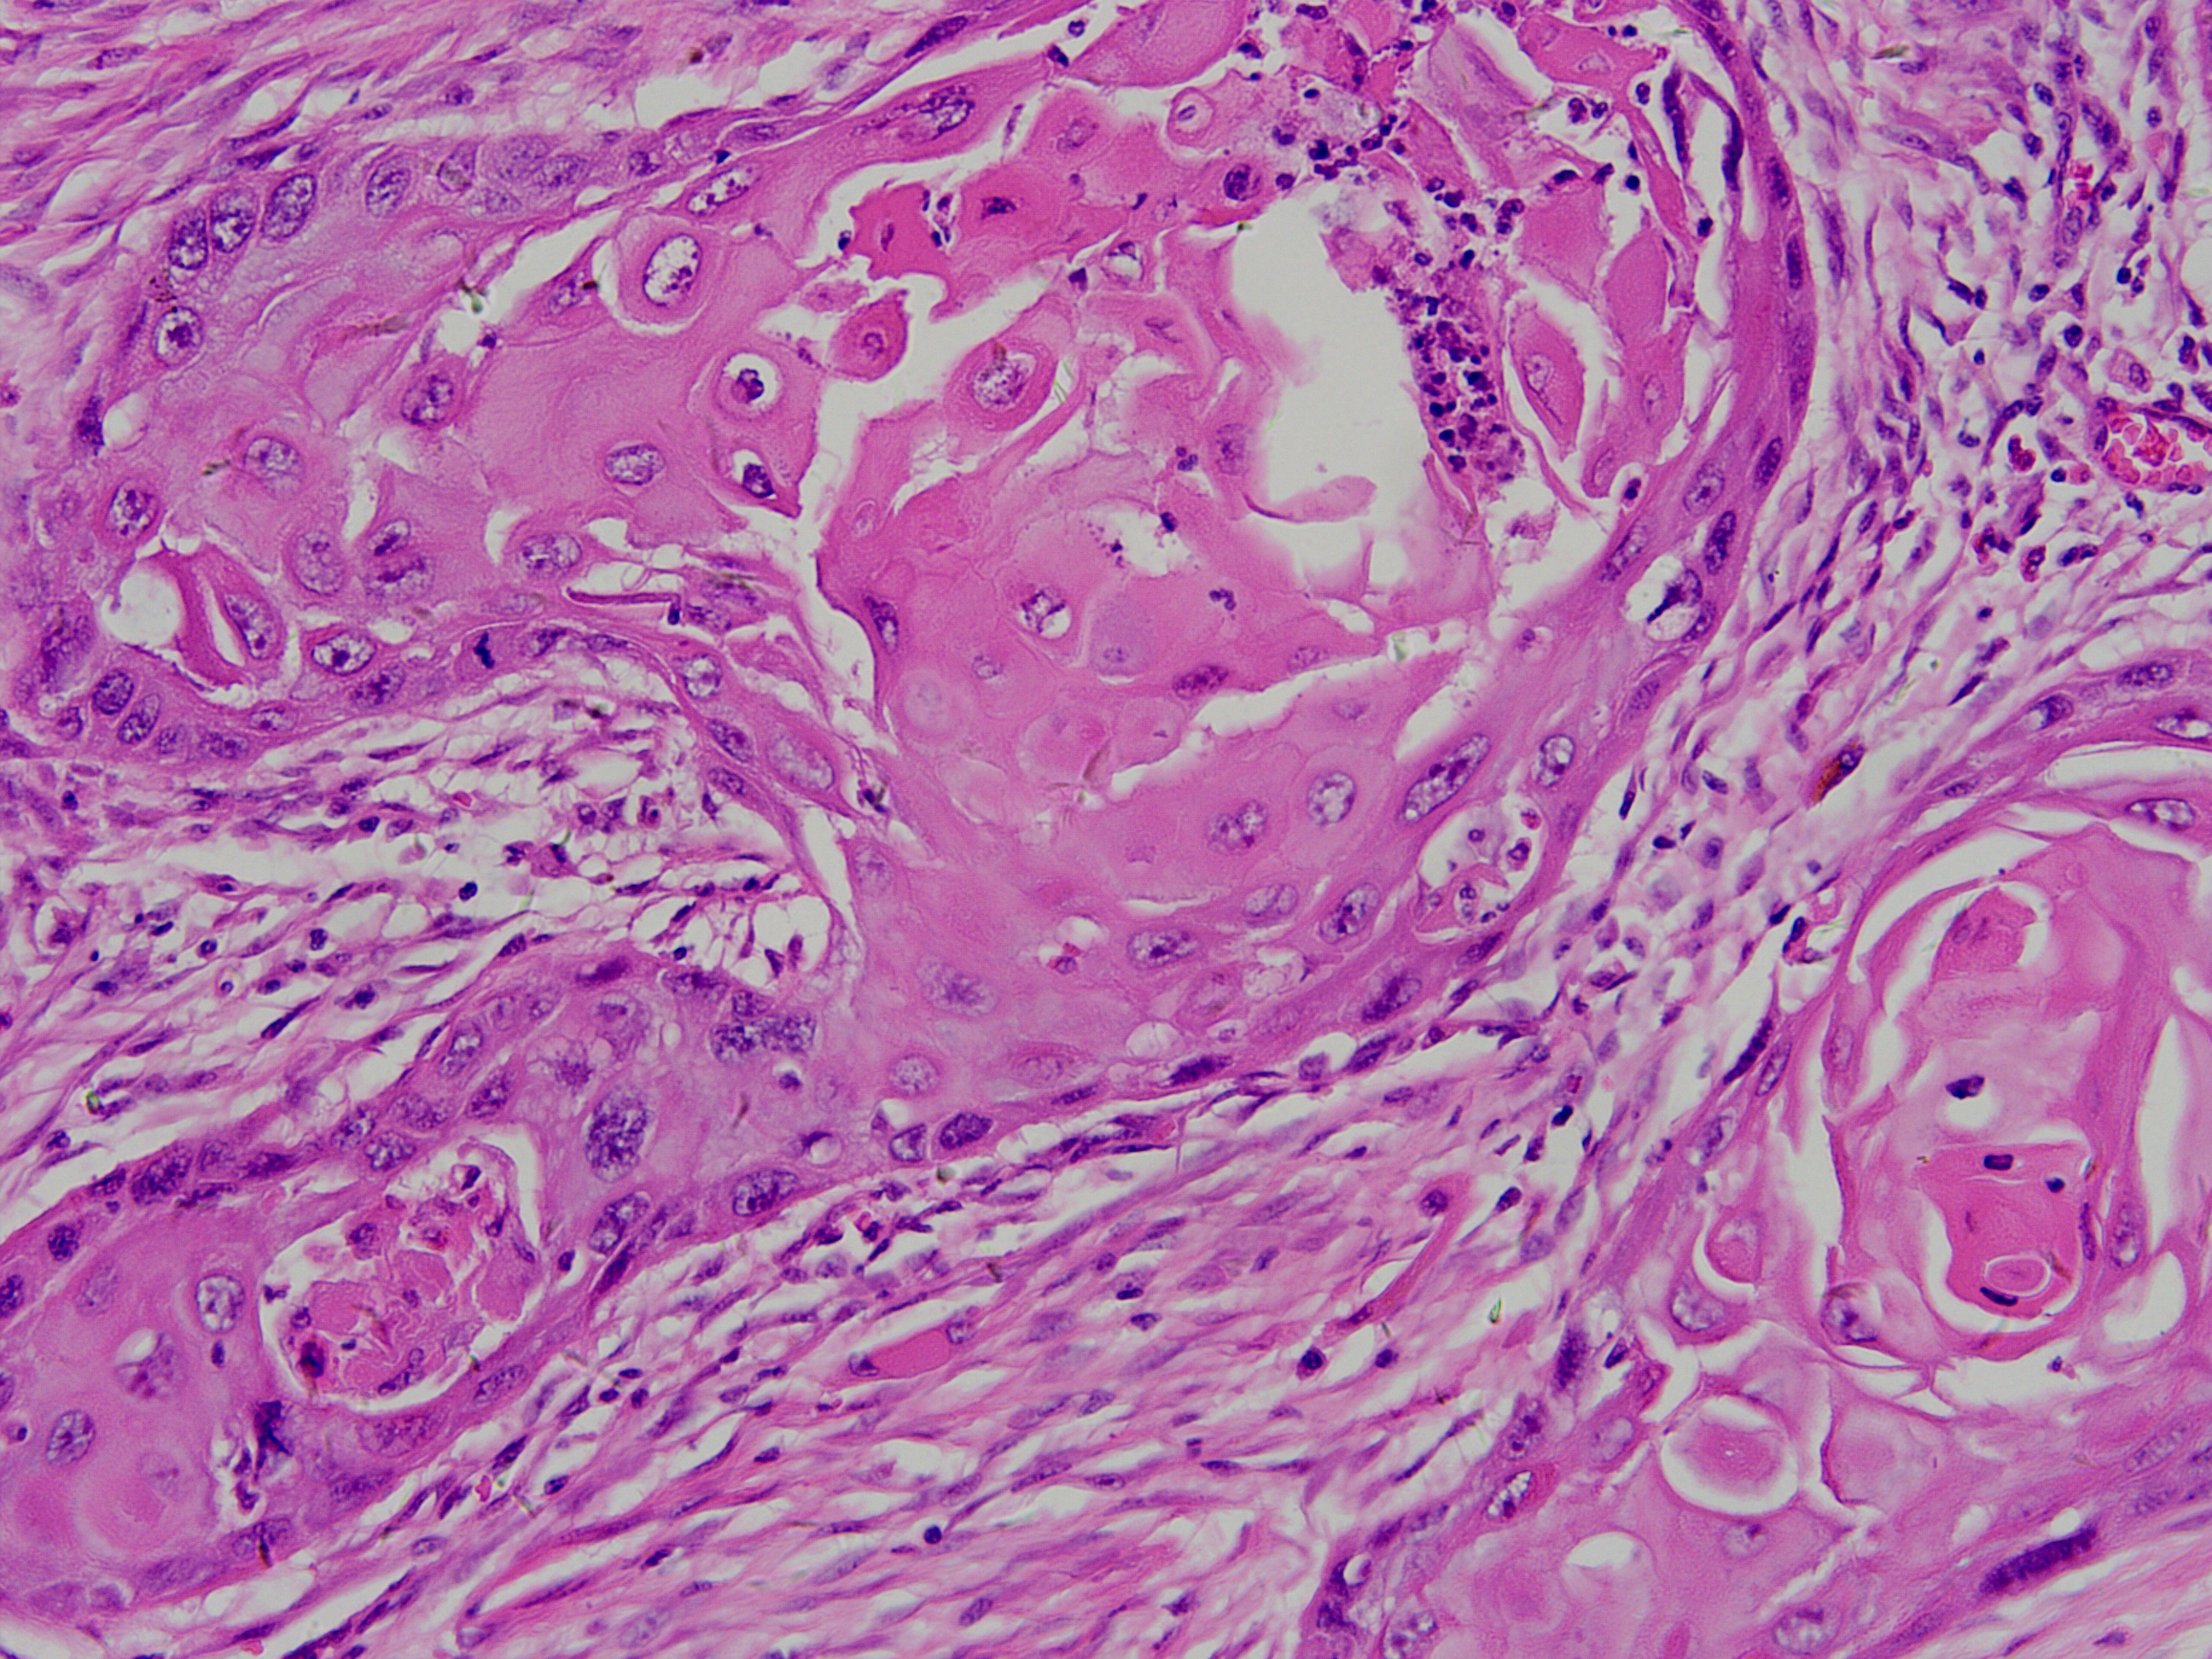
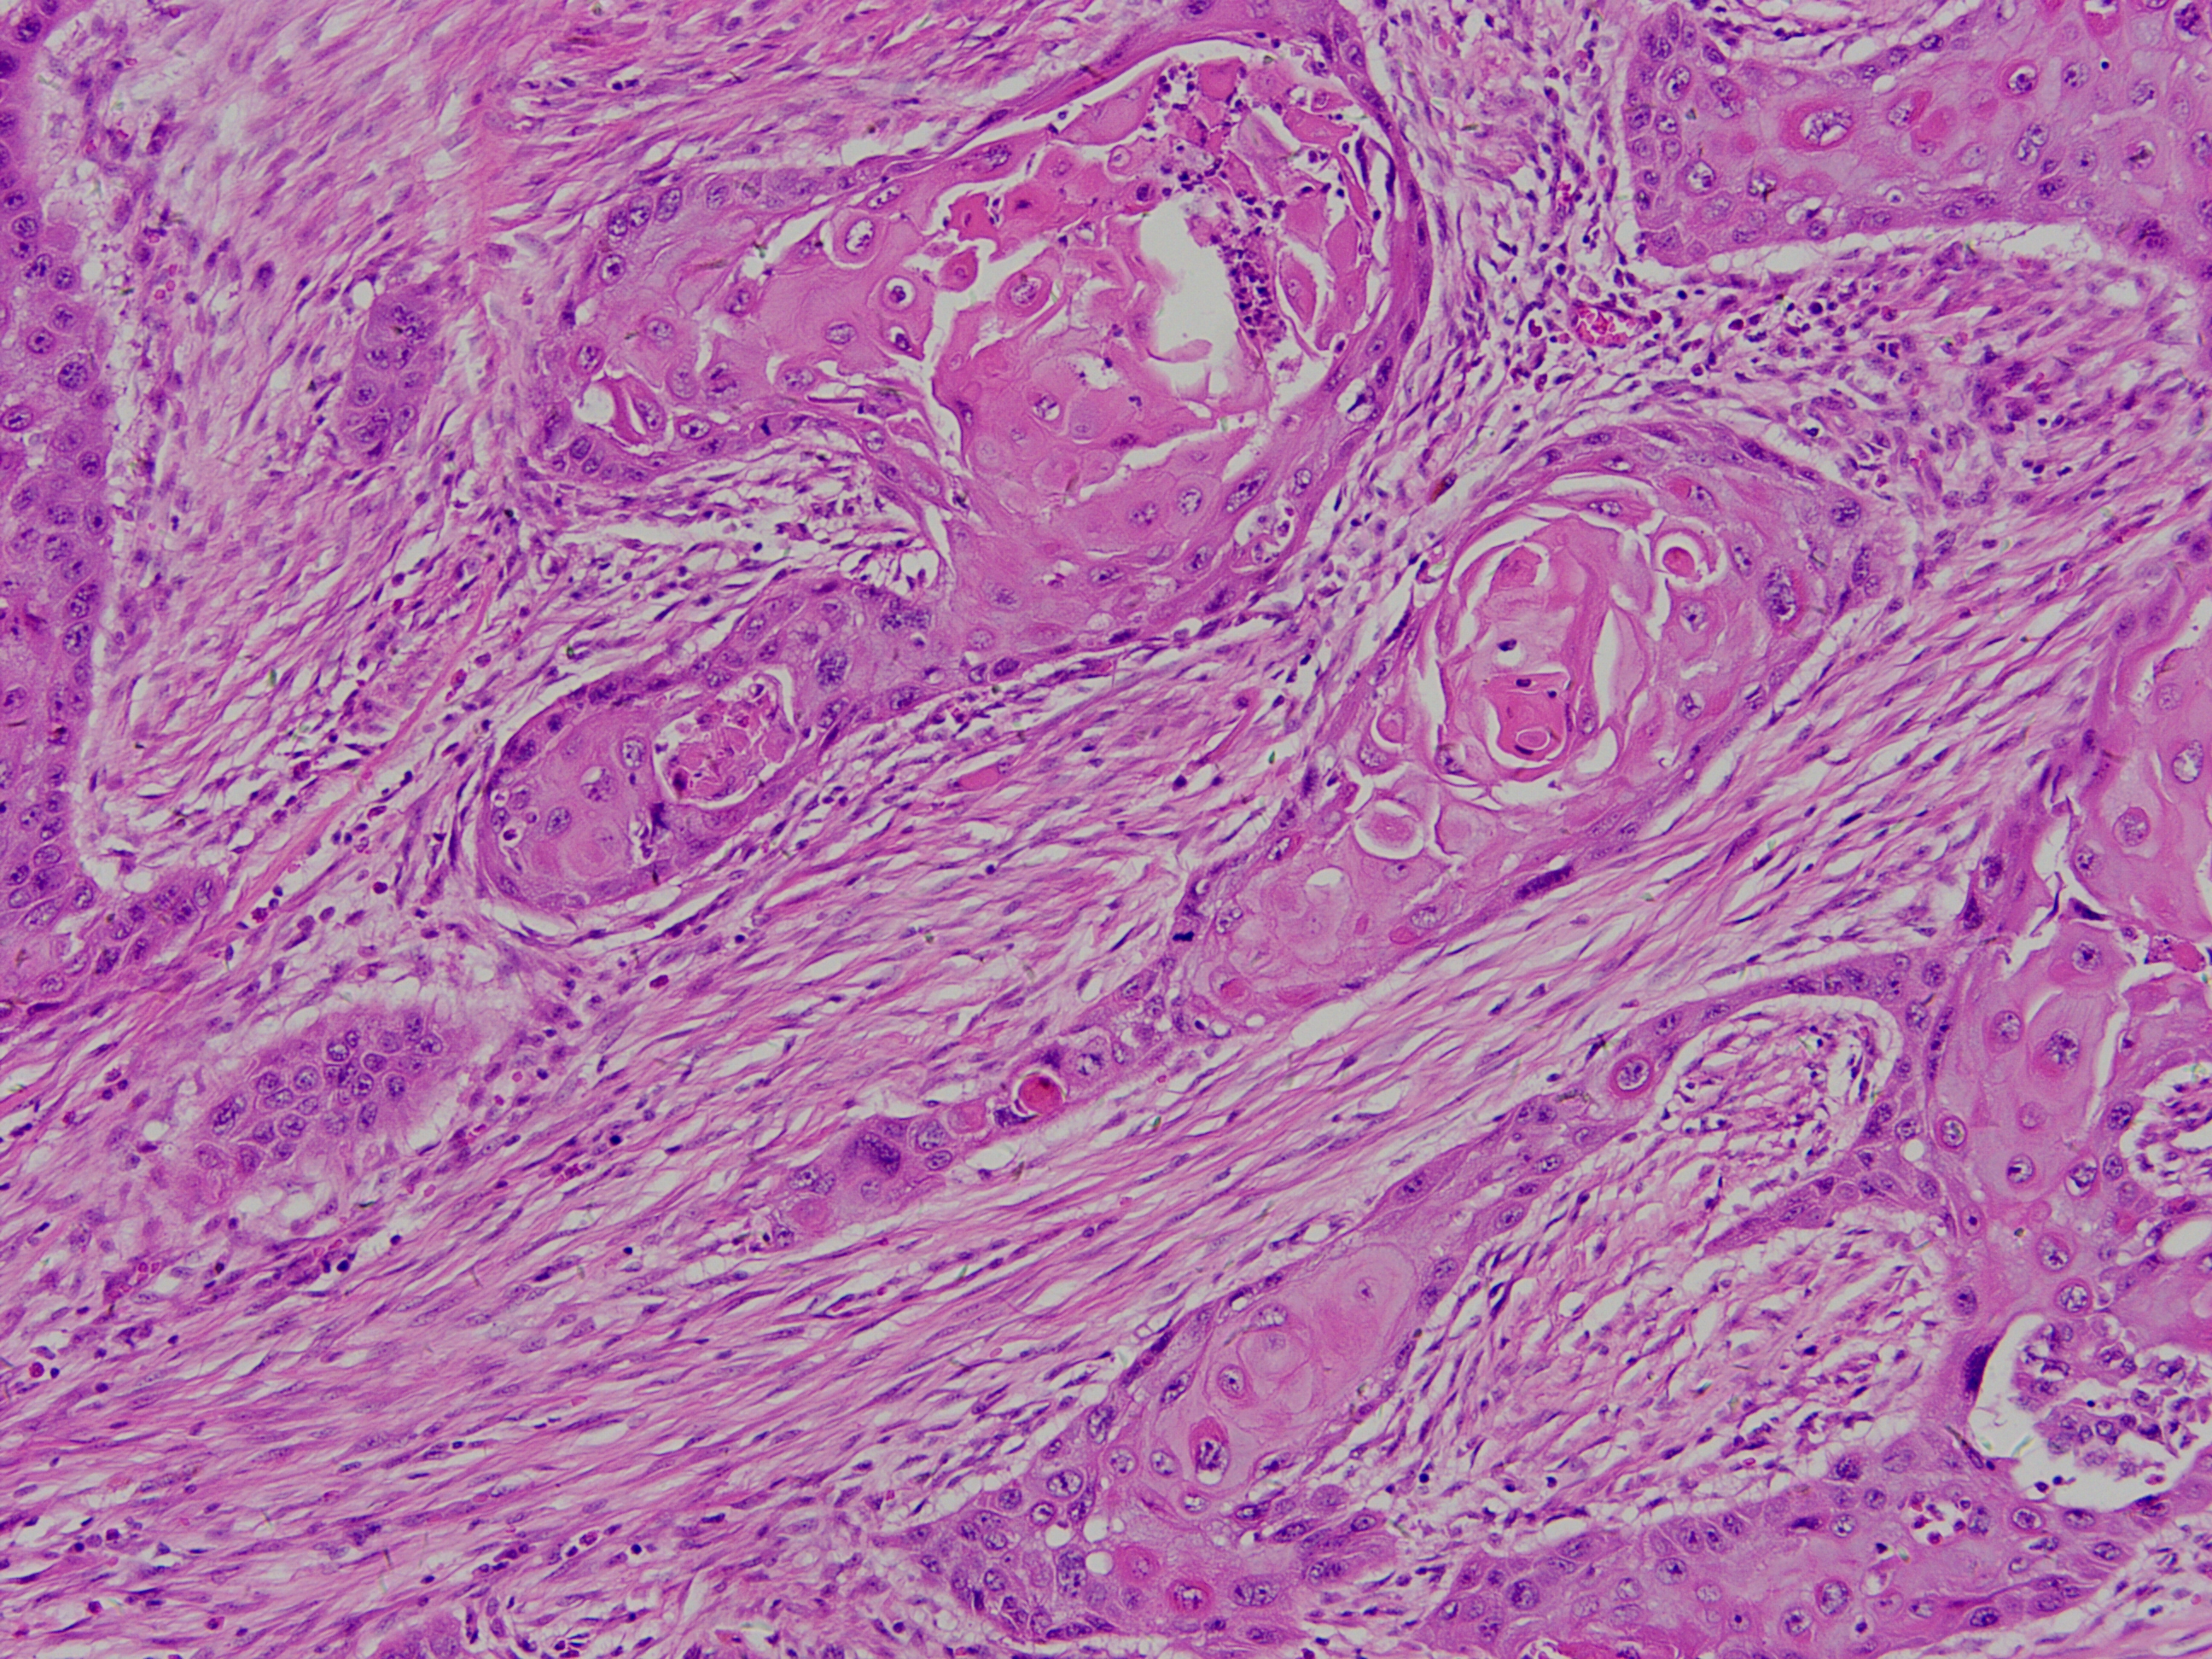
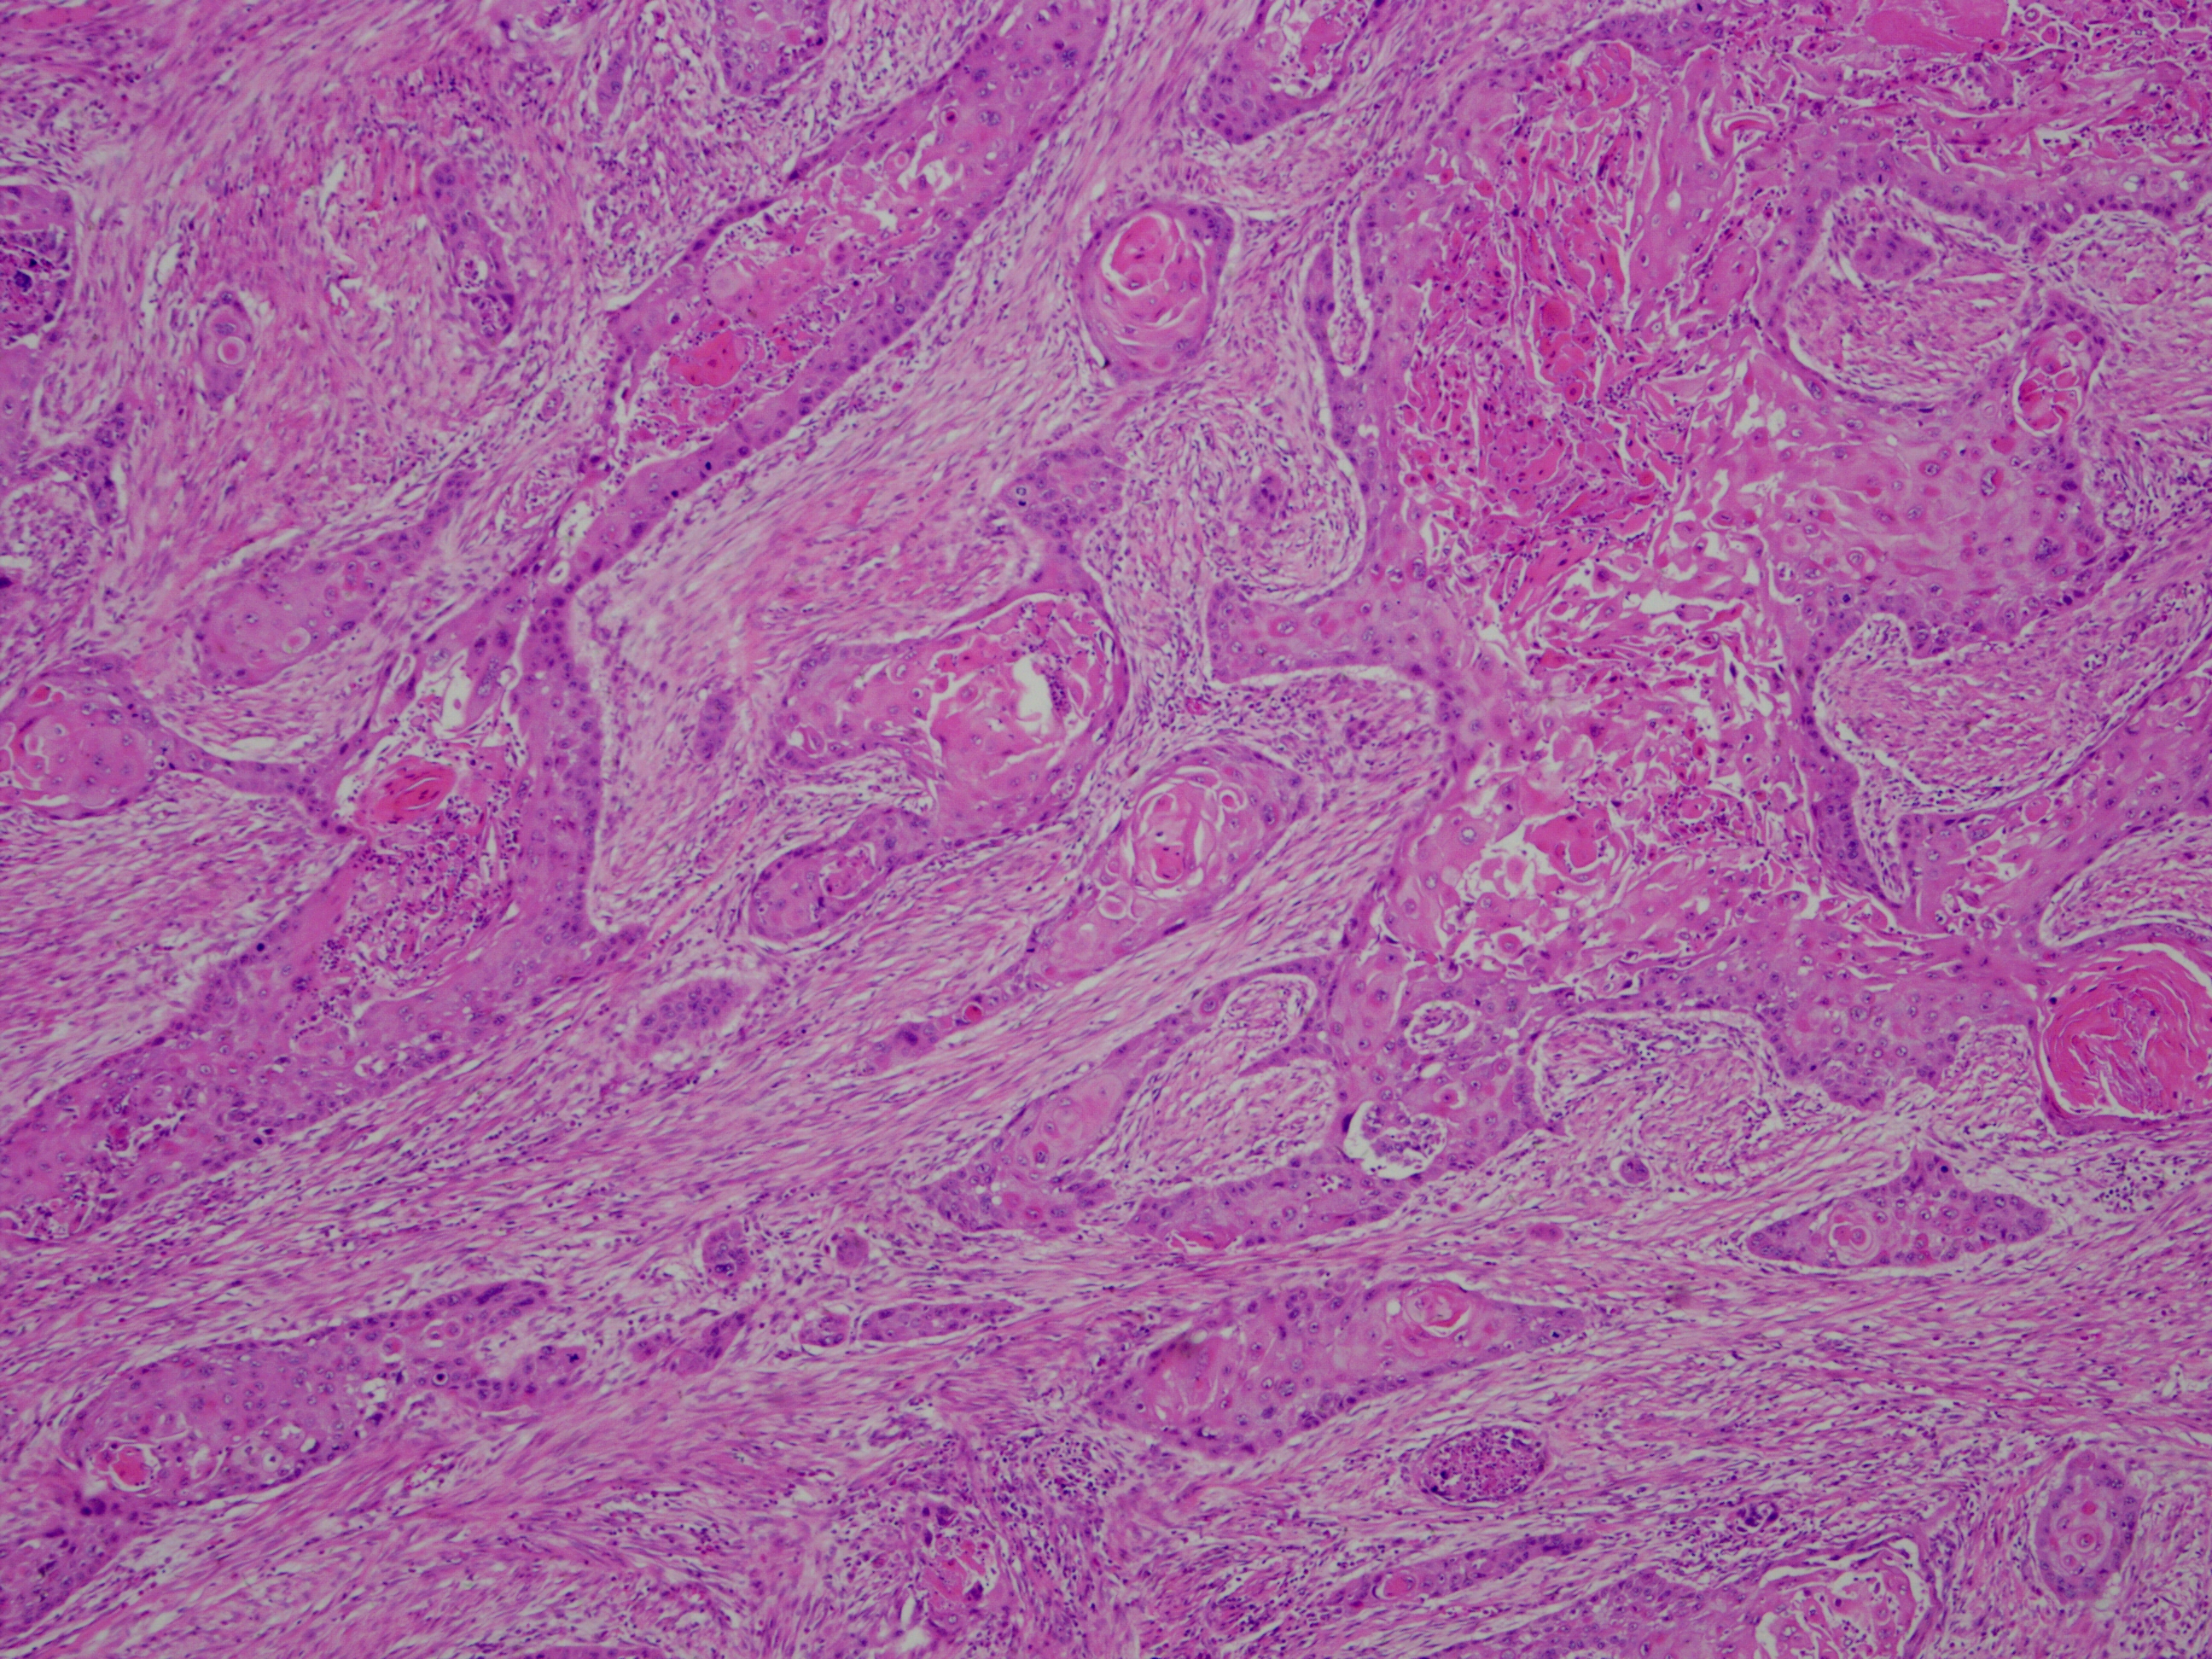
Three microscope photos at total magnifications of 200×, 100× and 40×, in that order: a lesion removed from the tongue, stained with H&E, showing the tumor core.
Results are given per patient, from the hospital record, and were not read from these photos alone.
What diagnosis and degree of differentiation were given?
Moderately differentiated squamous cell carcinoma (G2).
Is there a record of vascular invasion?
Yes, this was recorded.
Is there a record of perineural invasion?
Yes.
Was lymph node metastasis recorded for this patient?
Yes, this was recorded.
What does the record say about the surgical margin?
Clear of tumor.